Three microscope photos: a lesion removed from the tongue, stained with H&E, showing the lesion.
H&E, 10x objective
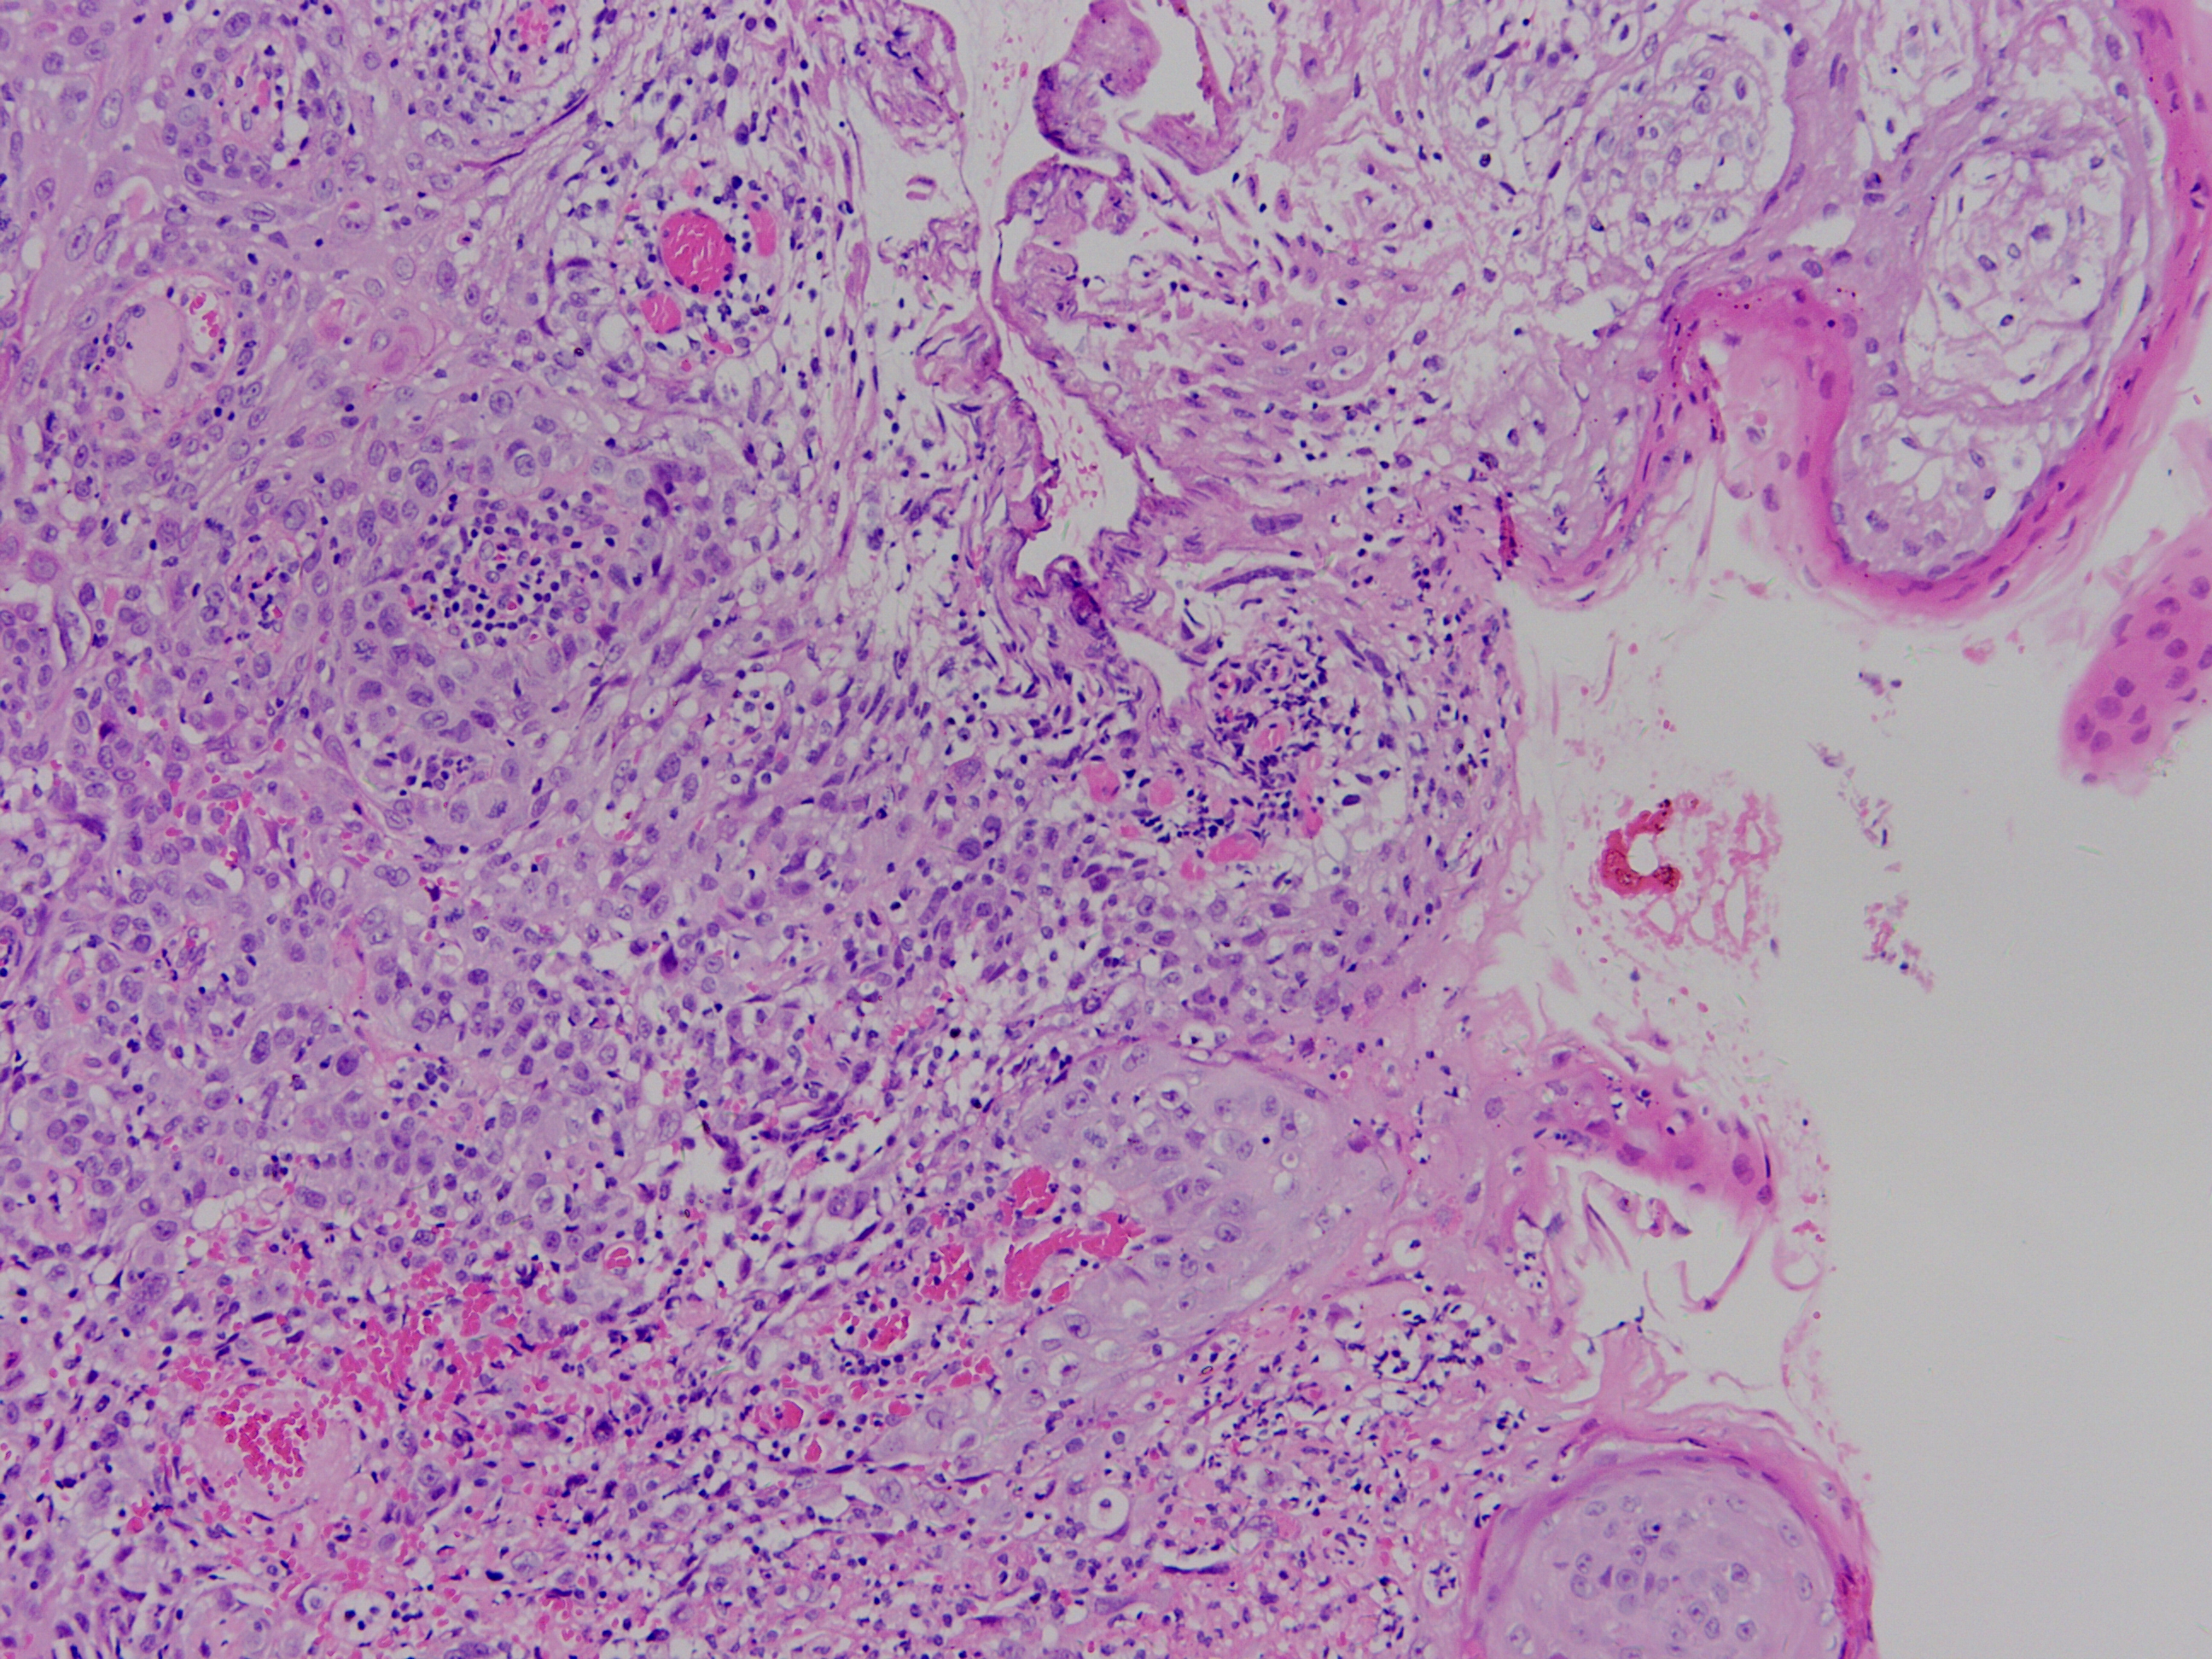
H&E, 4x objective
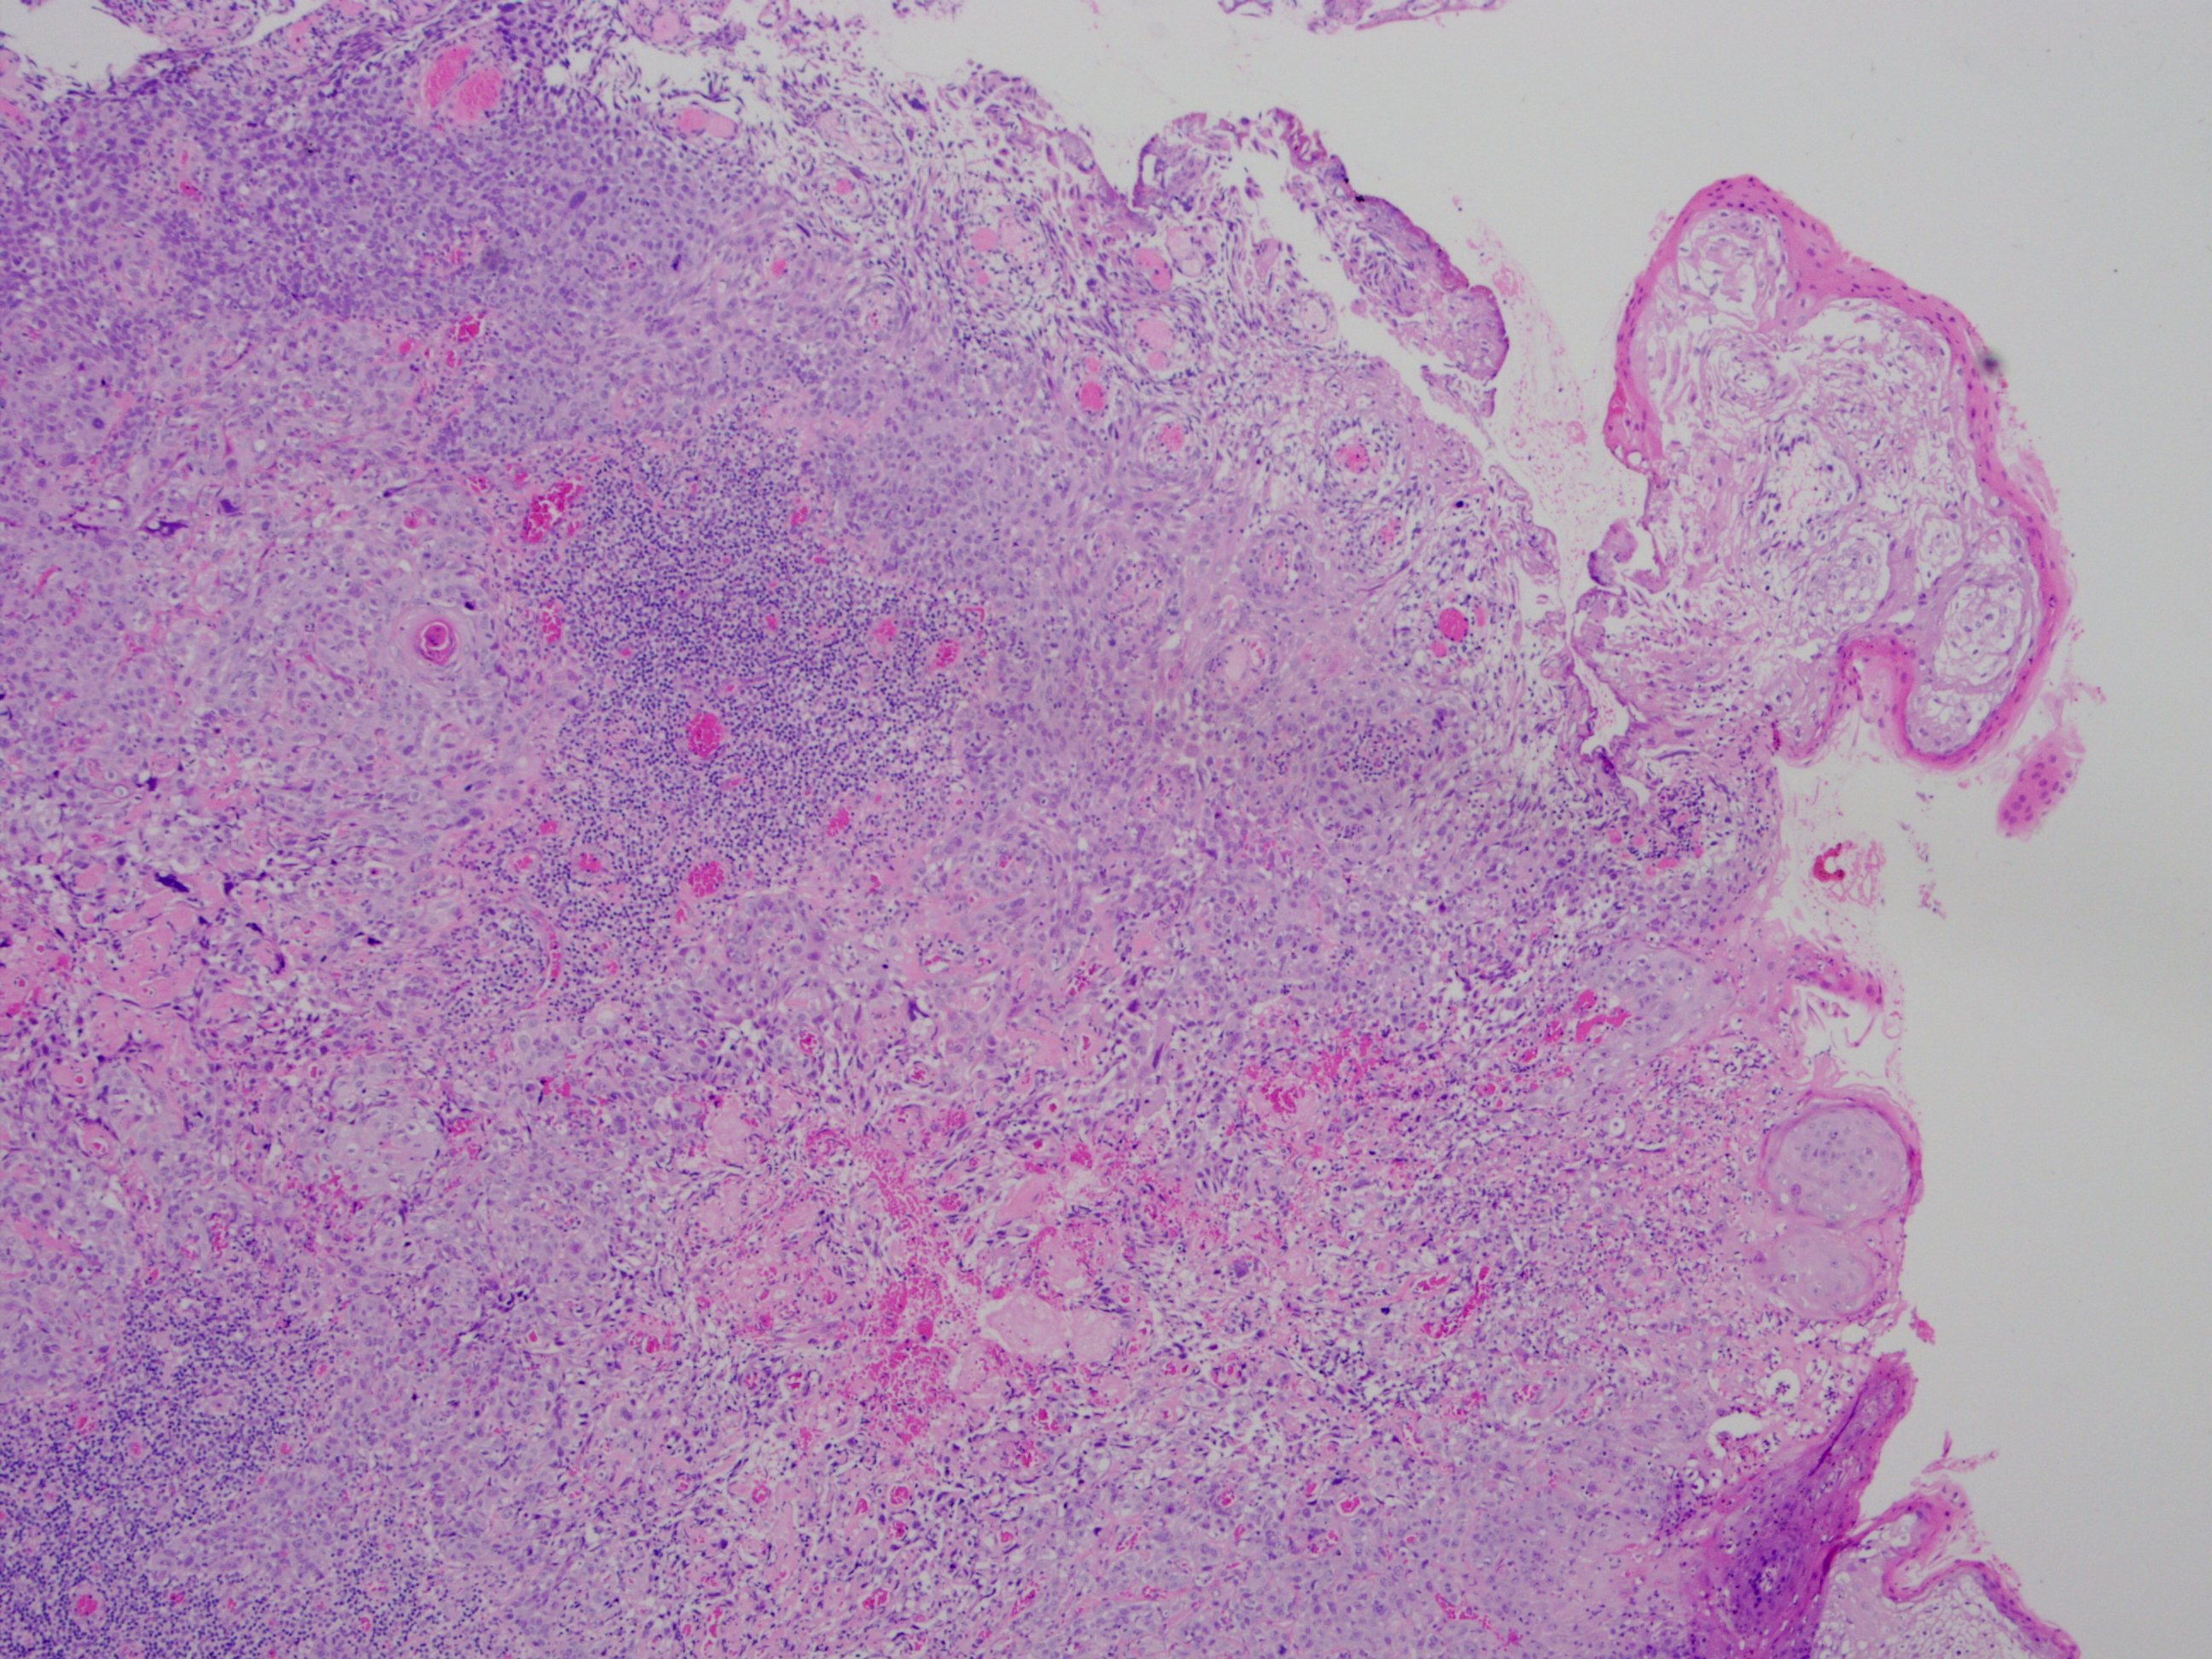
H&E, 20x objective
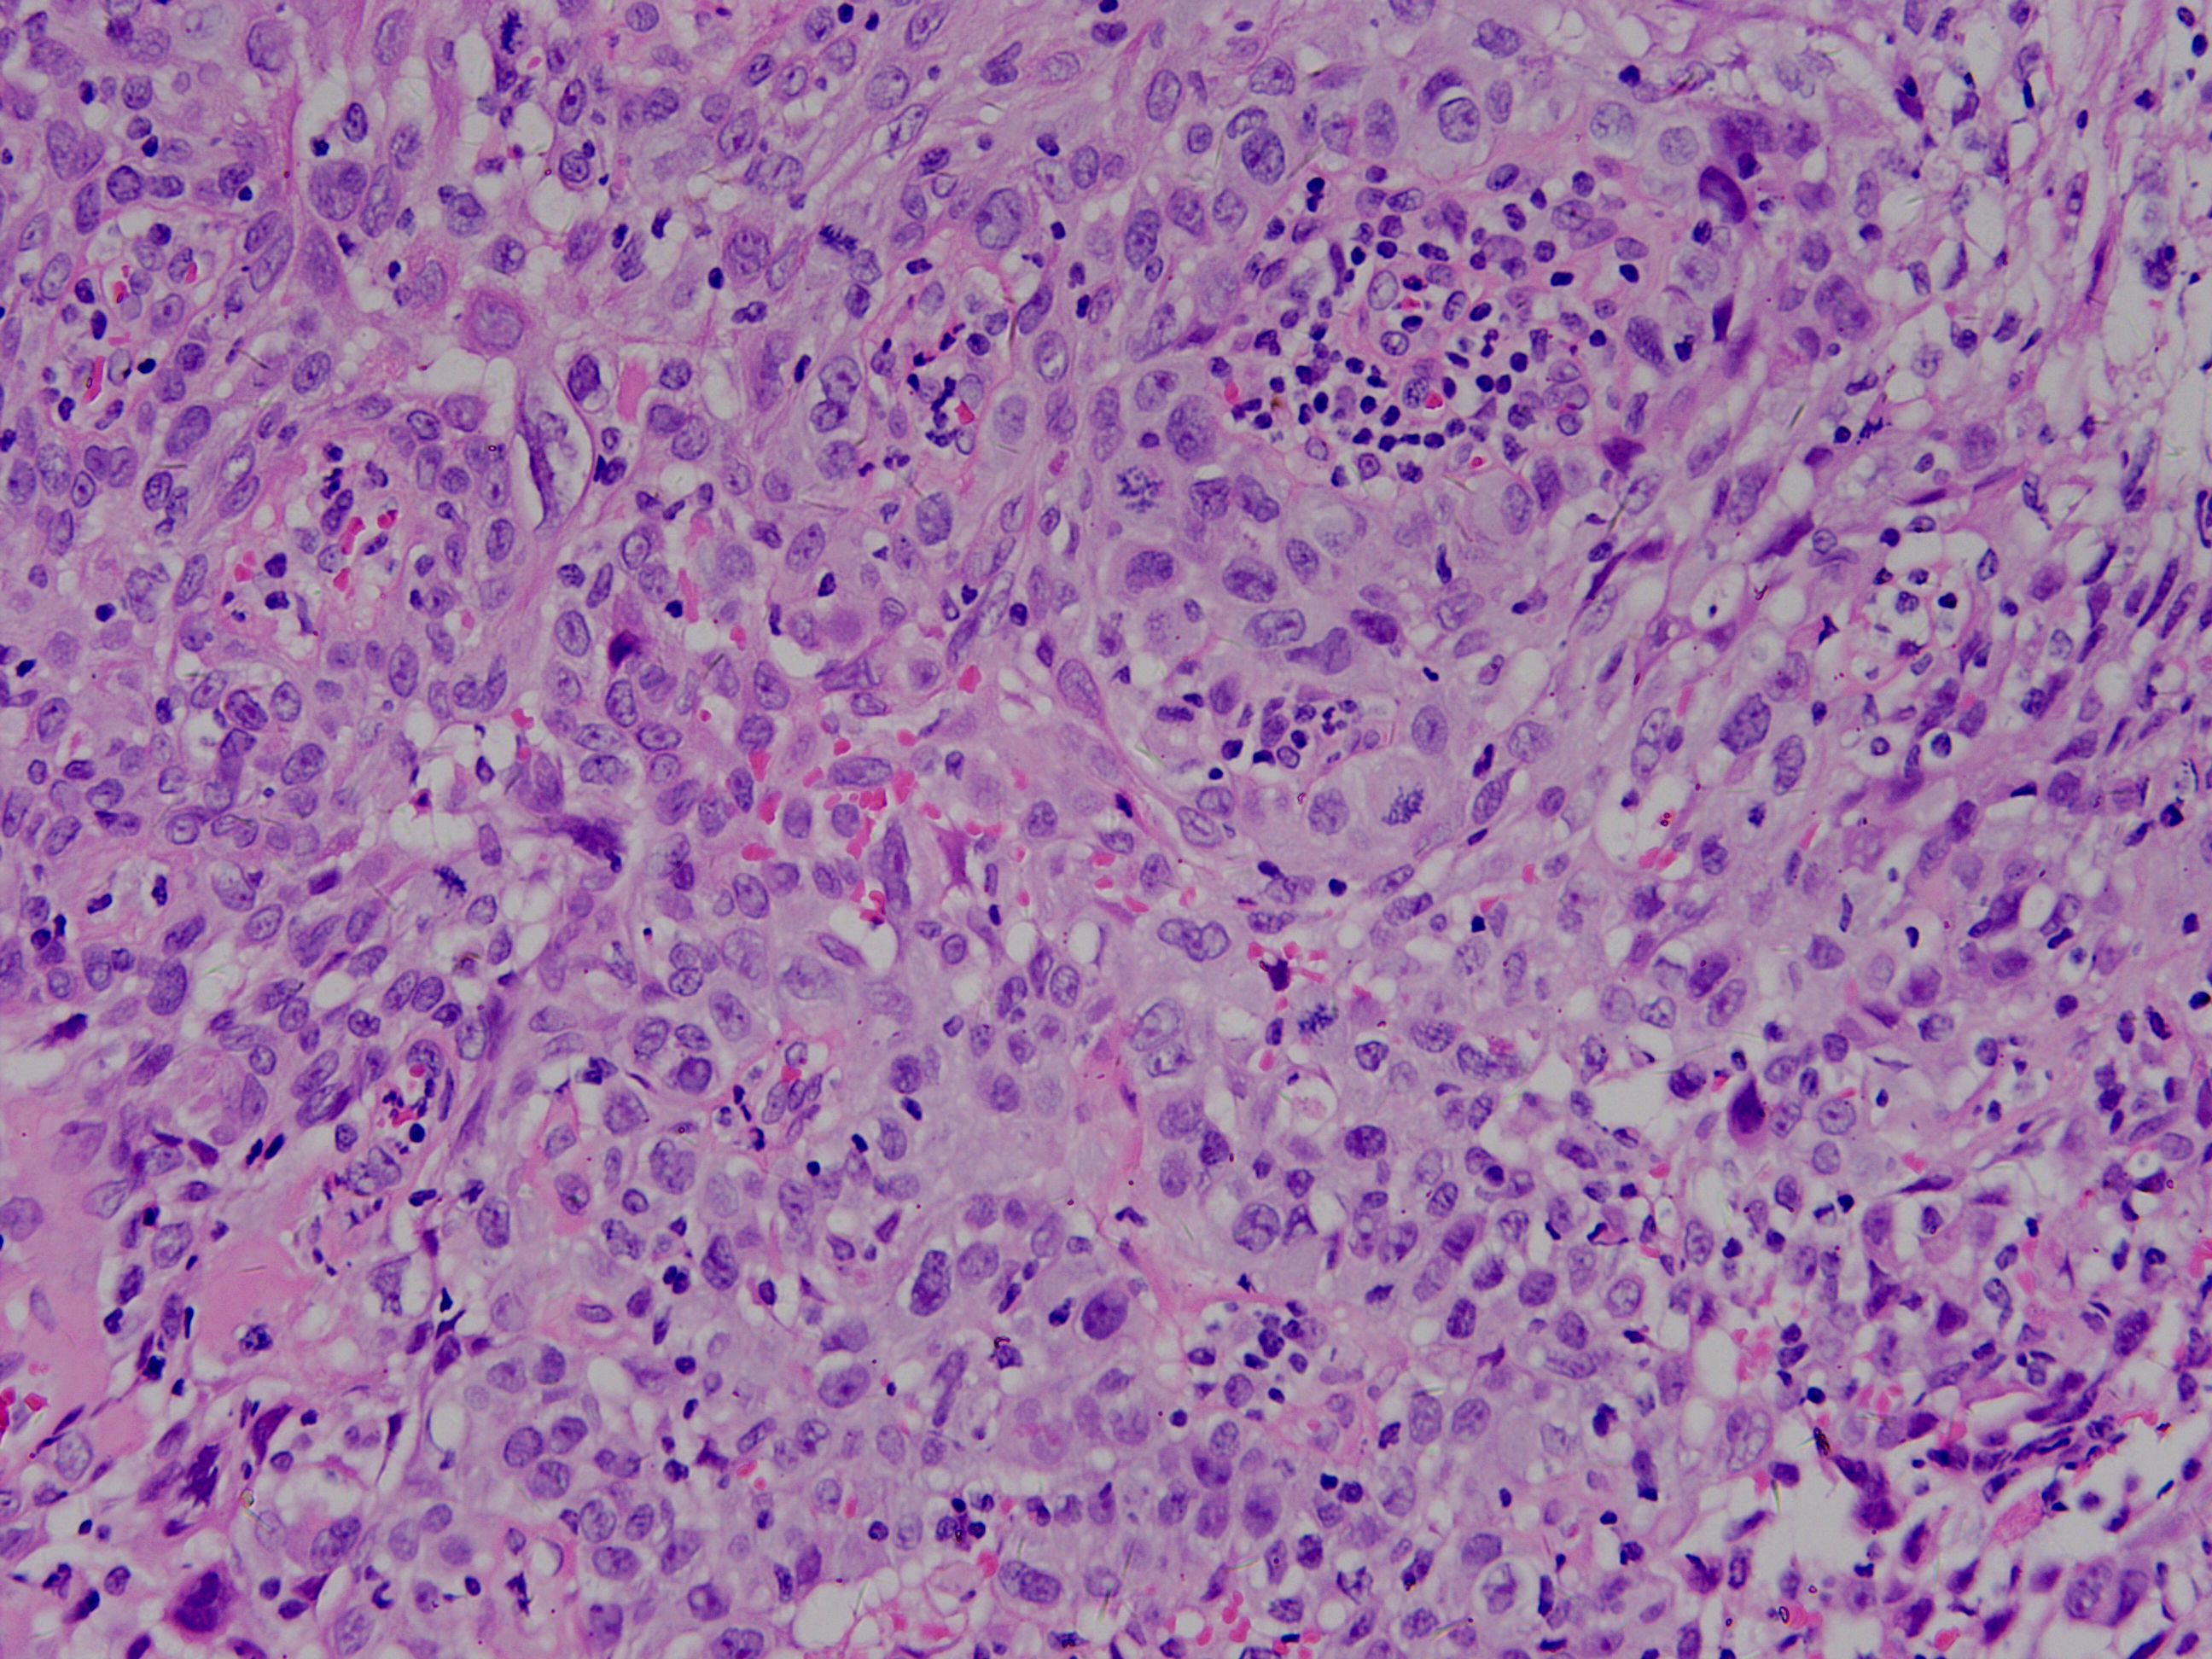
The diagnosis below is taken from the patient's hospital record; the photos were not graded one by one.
The recorded diagnosis is moderately differentiated squamous cell carcinoma of the tongue.